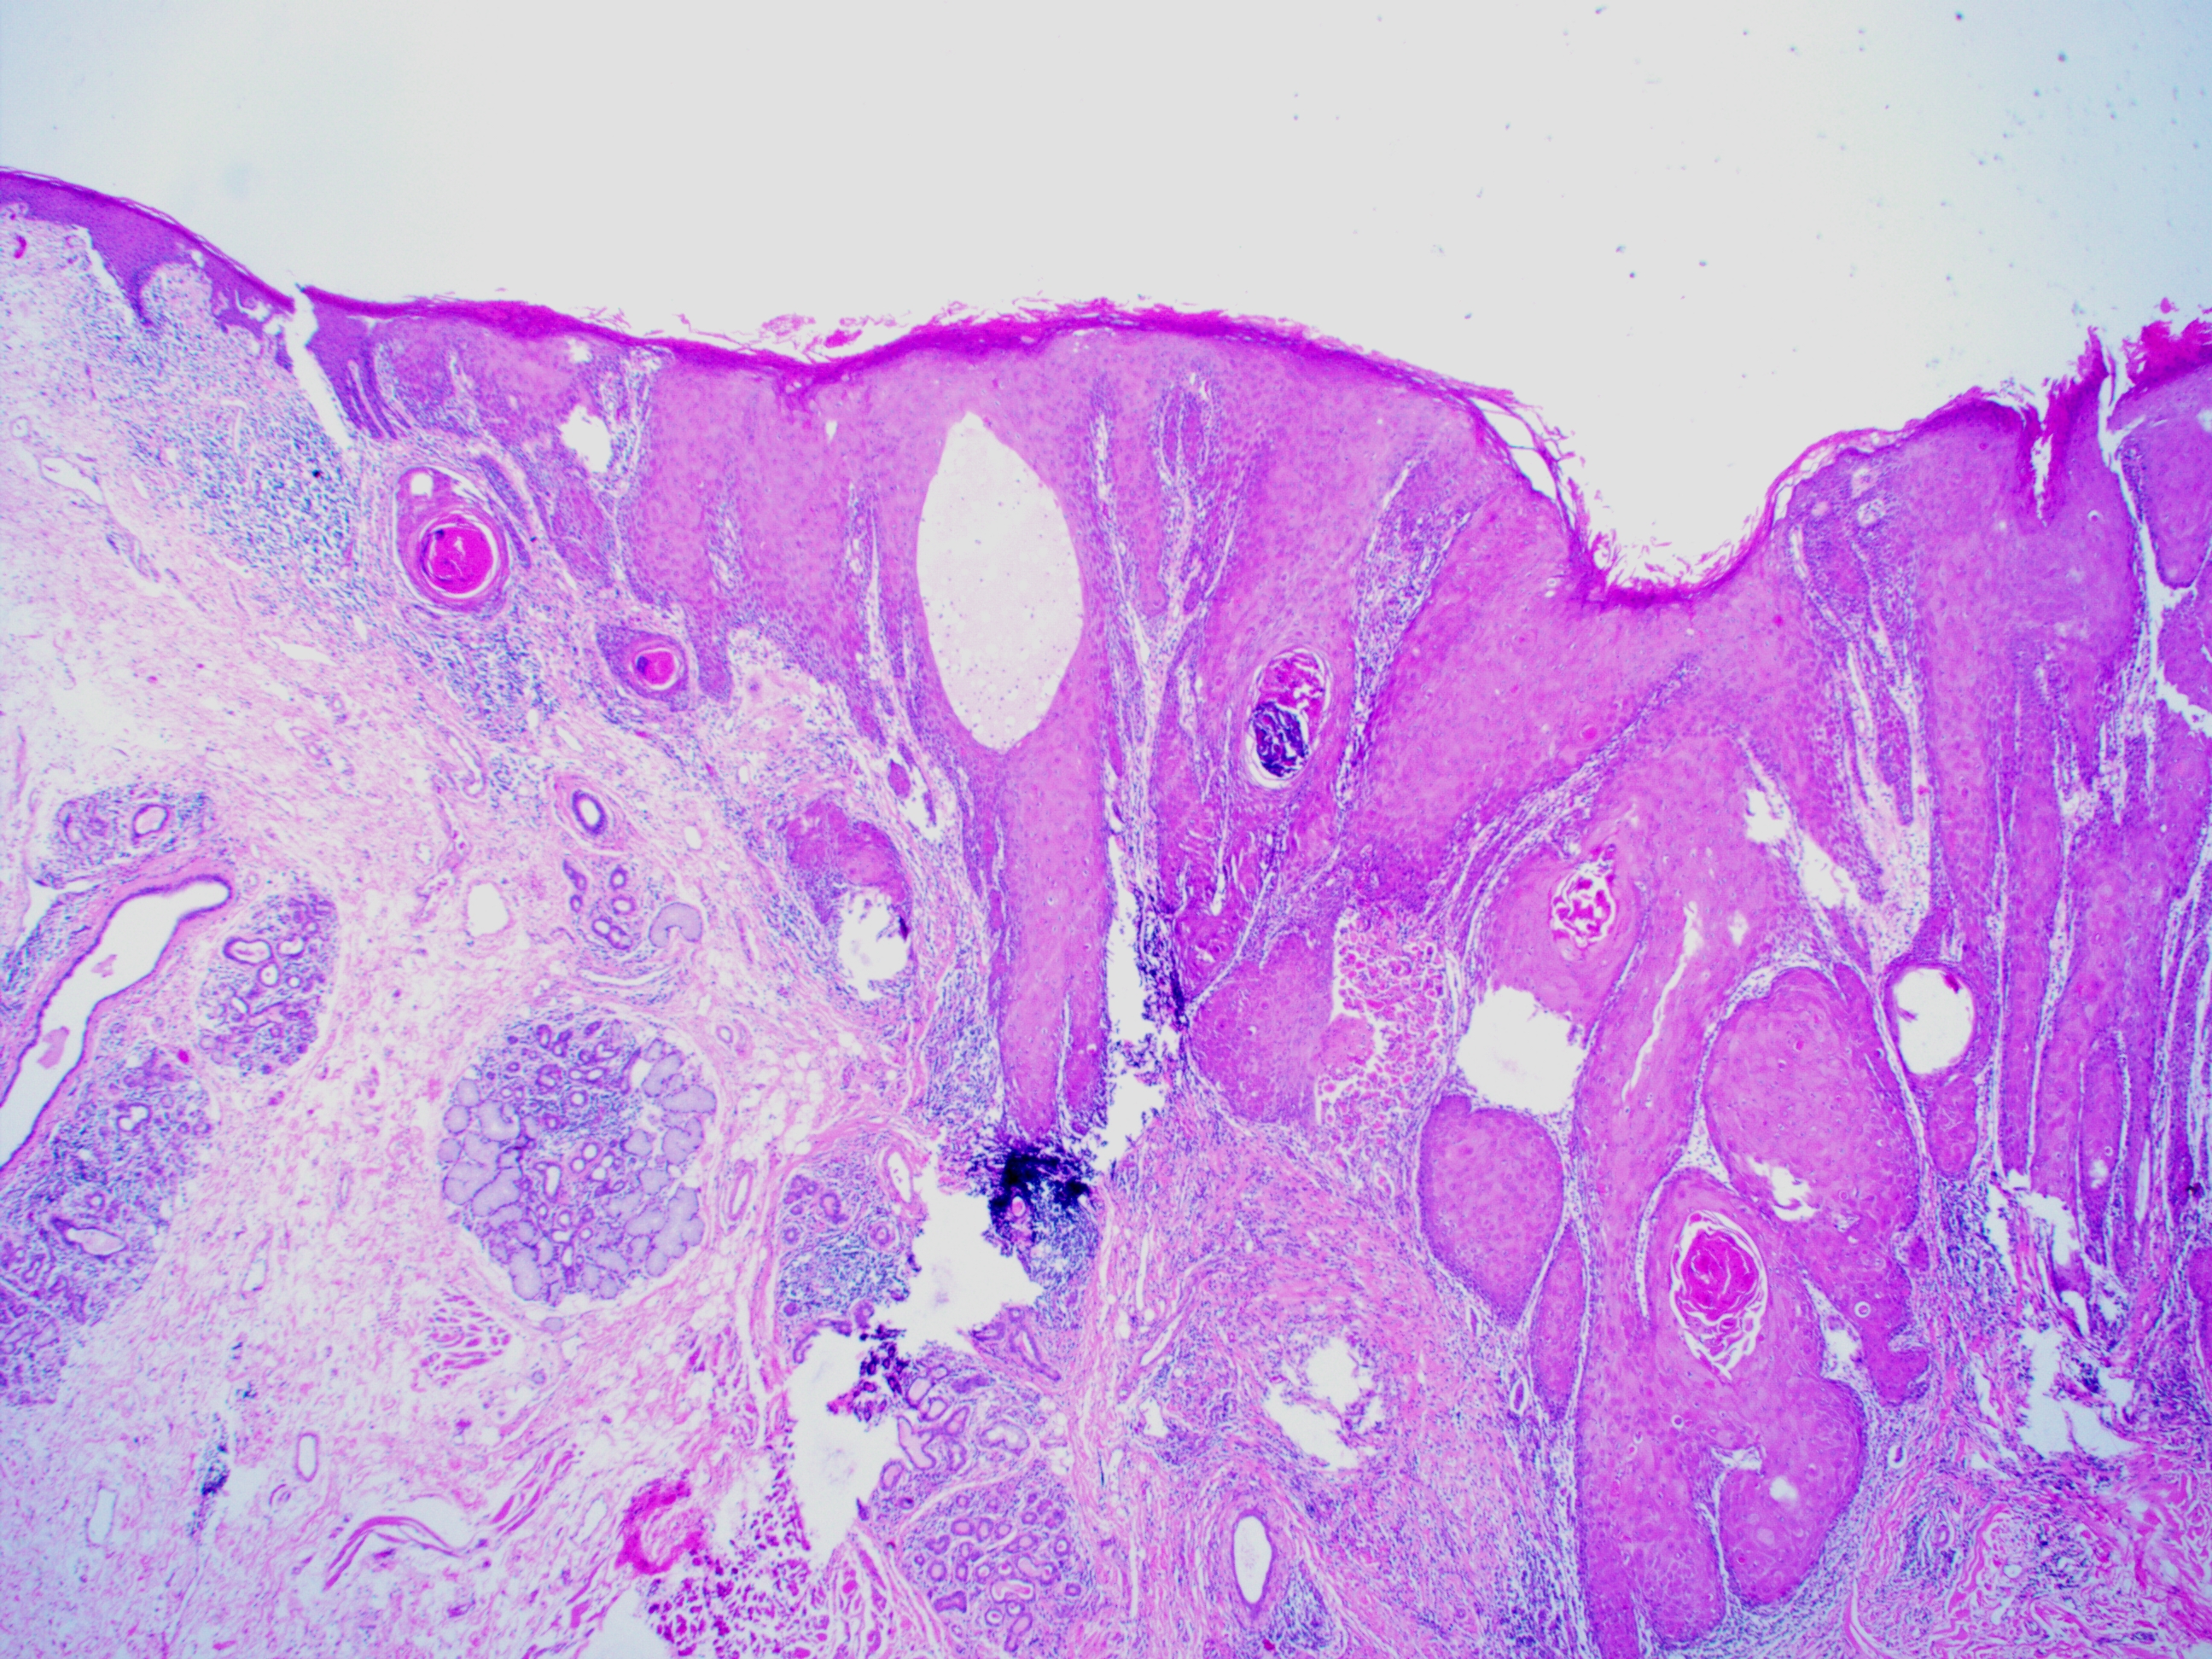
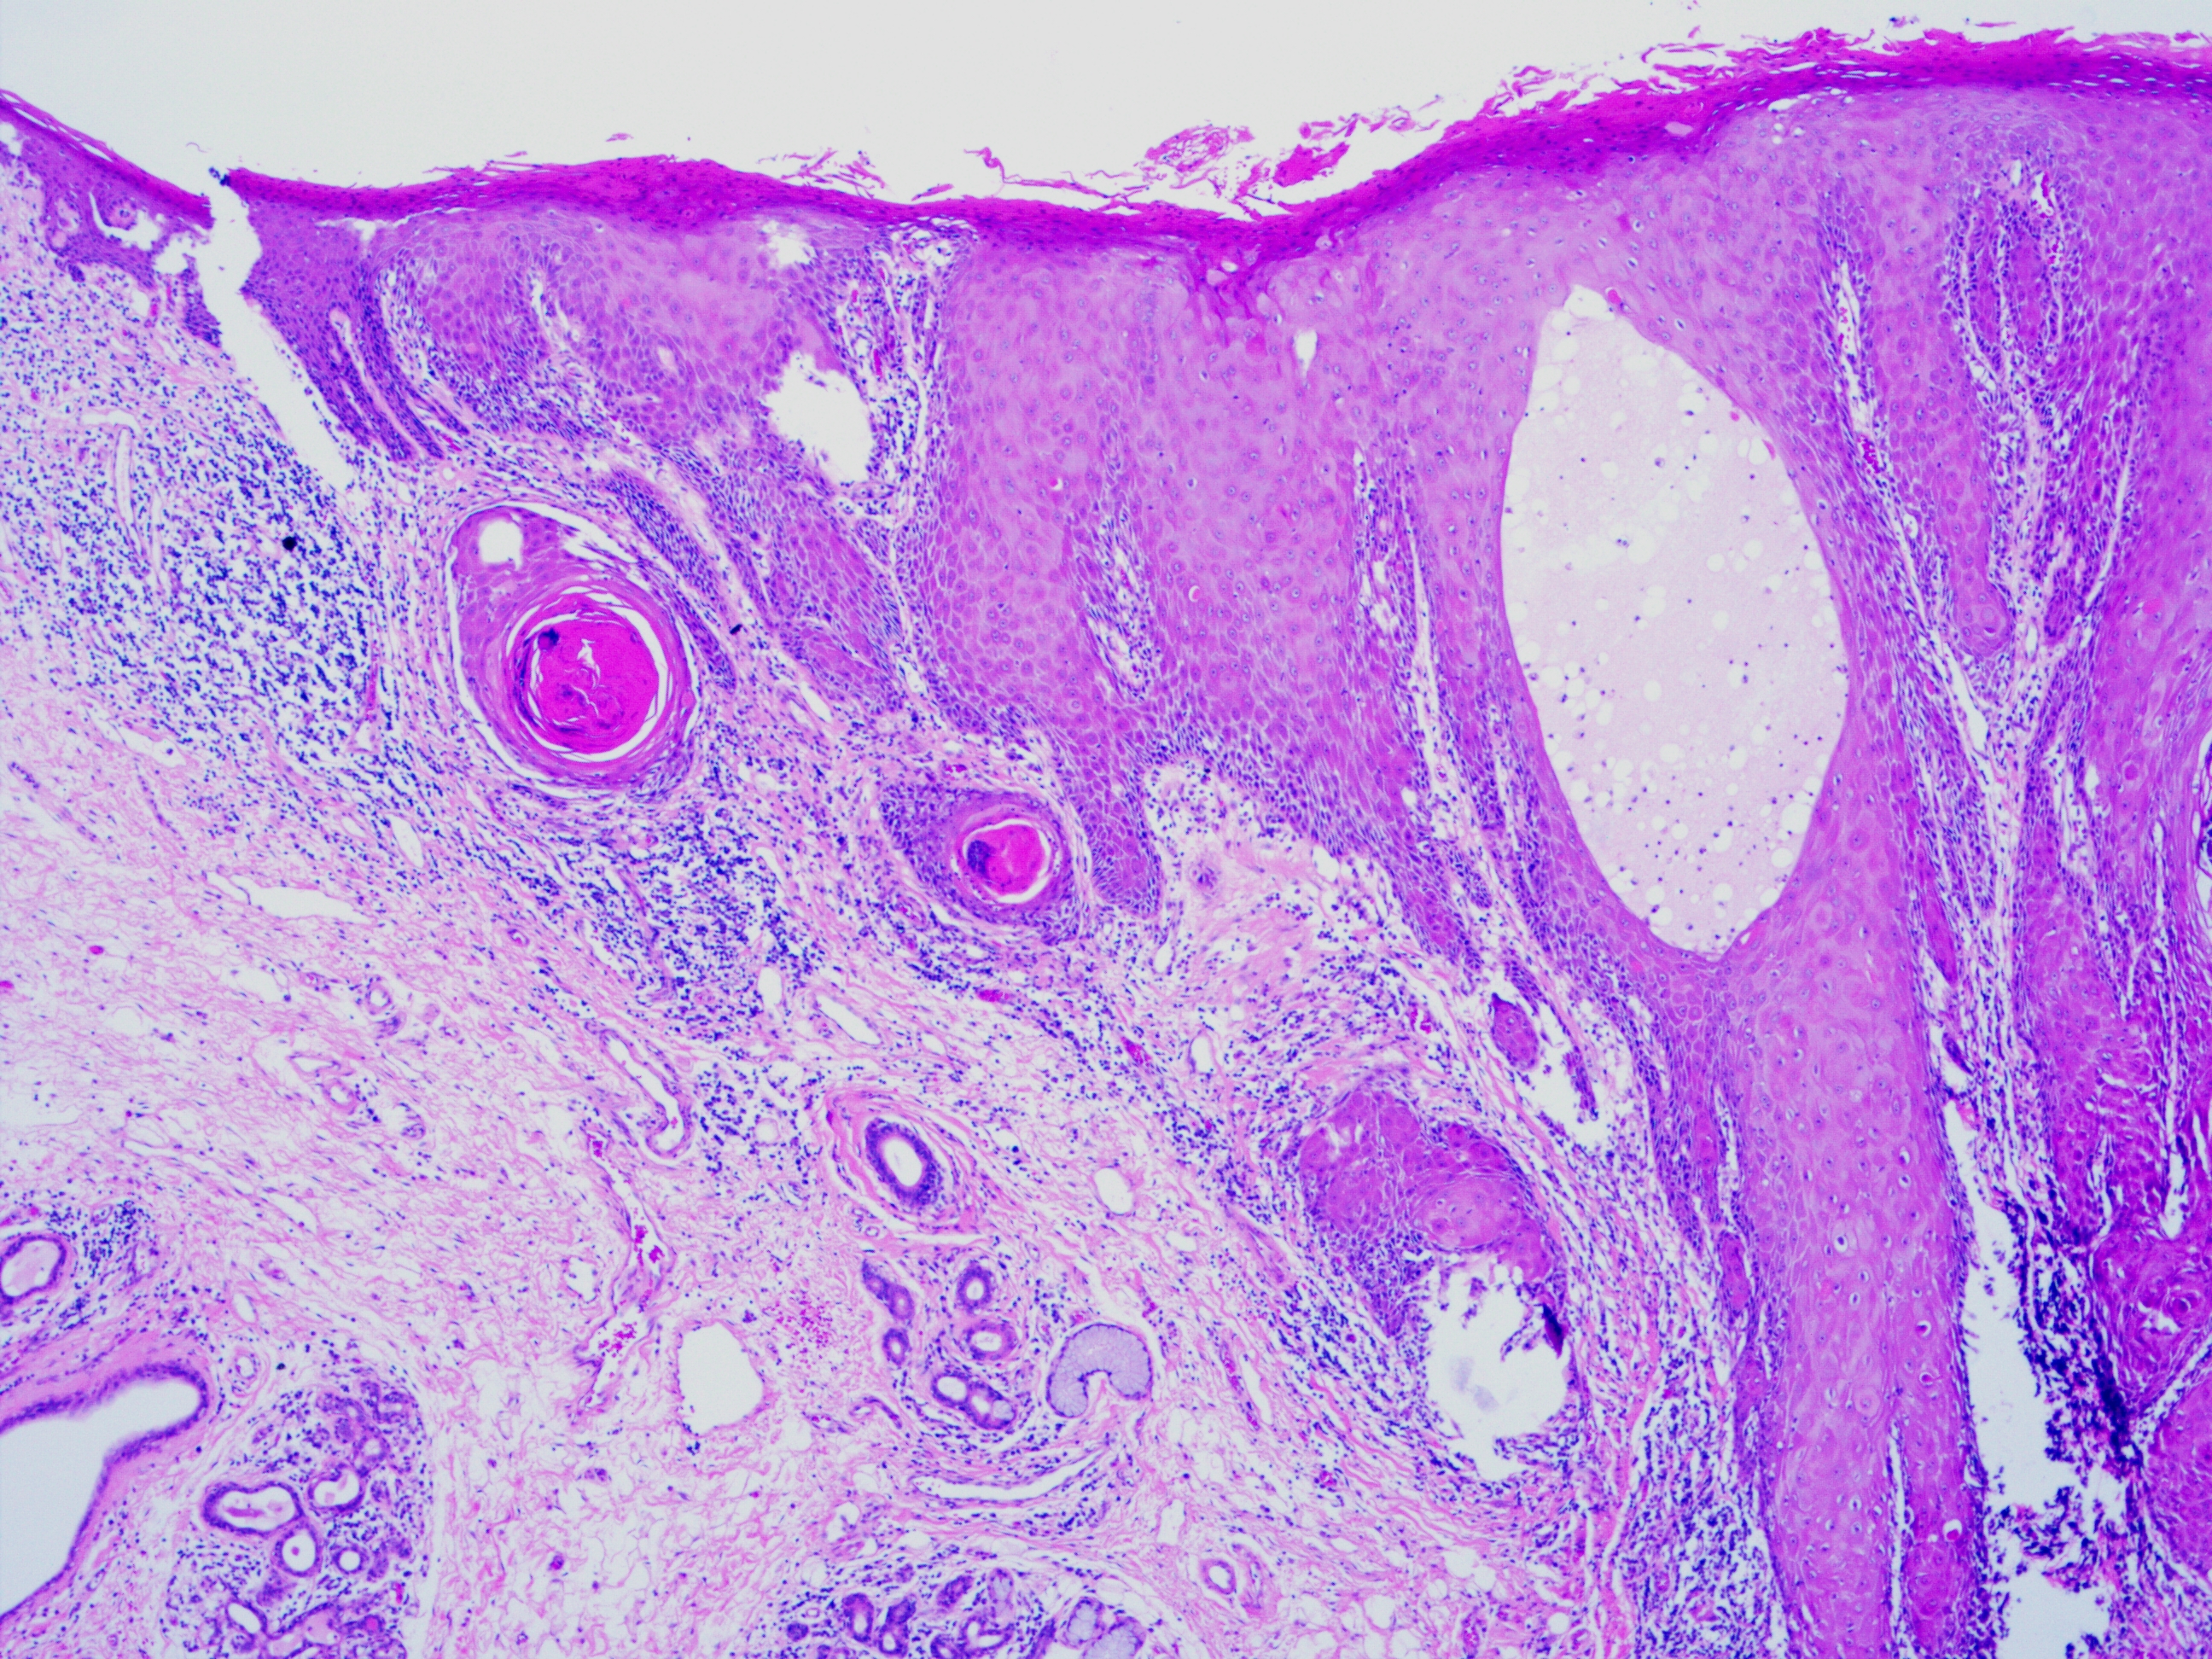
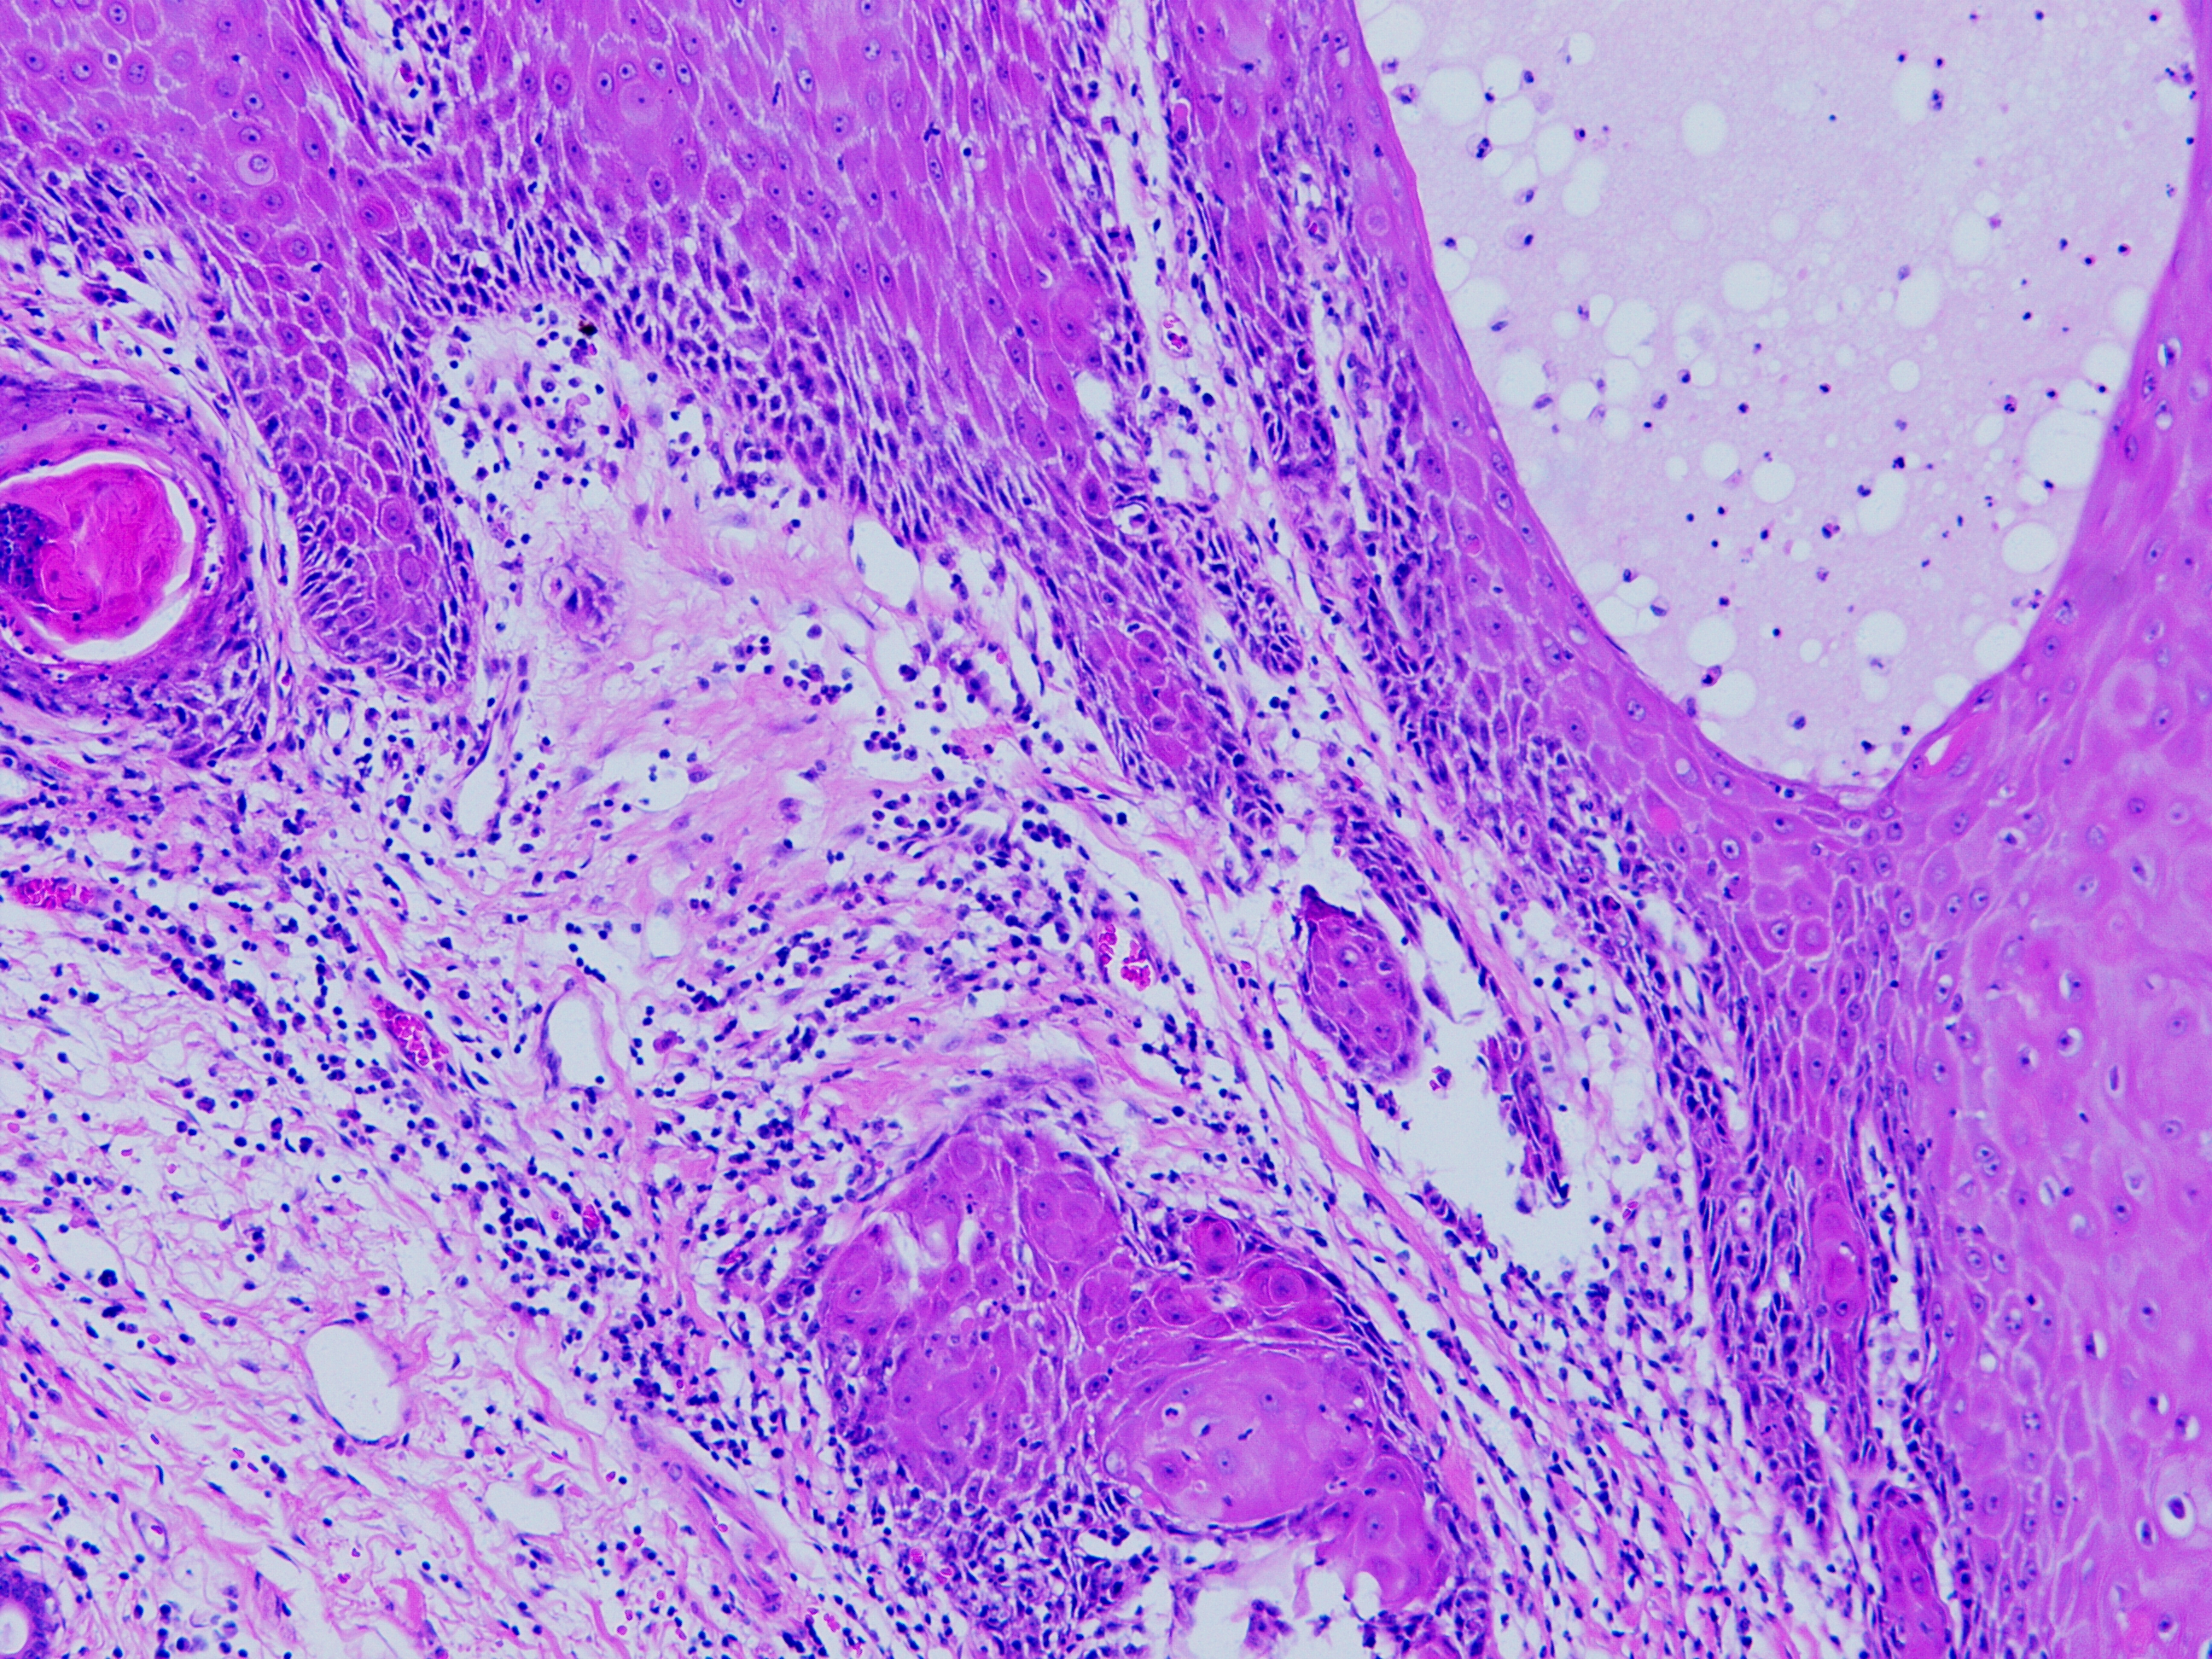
Hematoxylin and eosin section from the gingiva or jaw, with the lesion photographed through the microscope at total magnifications of 20×, 40× and 100×, in that order.
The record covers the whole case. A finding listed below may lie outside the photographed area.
The recorded diagnosis is oral squamous cell carcinoma, well differentiated. There is no record of vascular invasion, perineural invasion (PNI) or regional lymph node metastasis. The resection margin was recorded as negative.